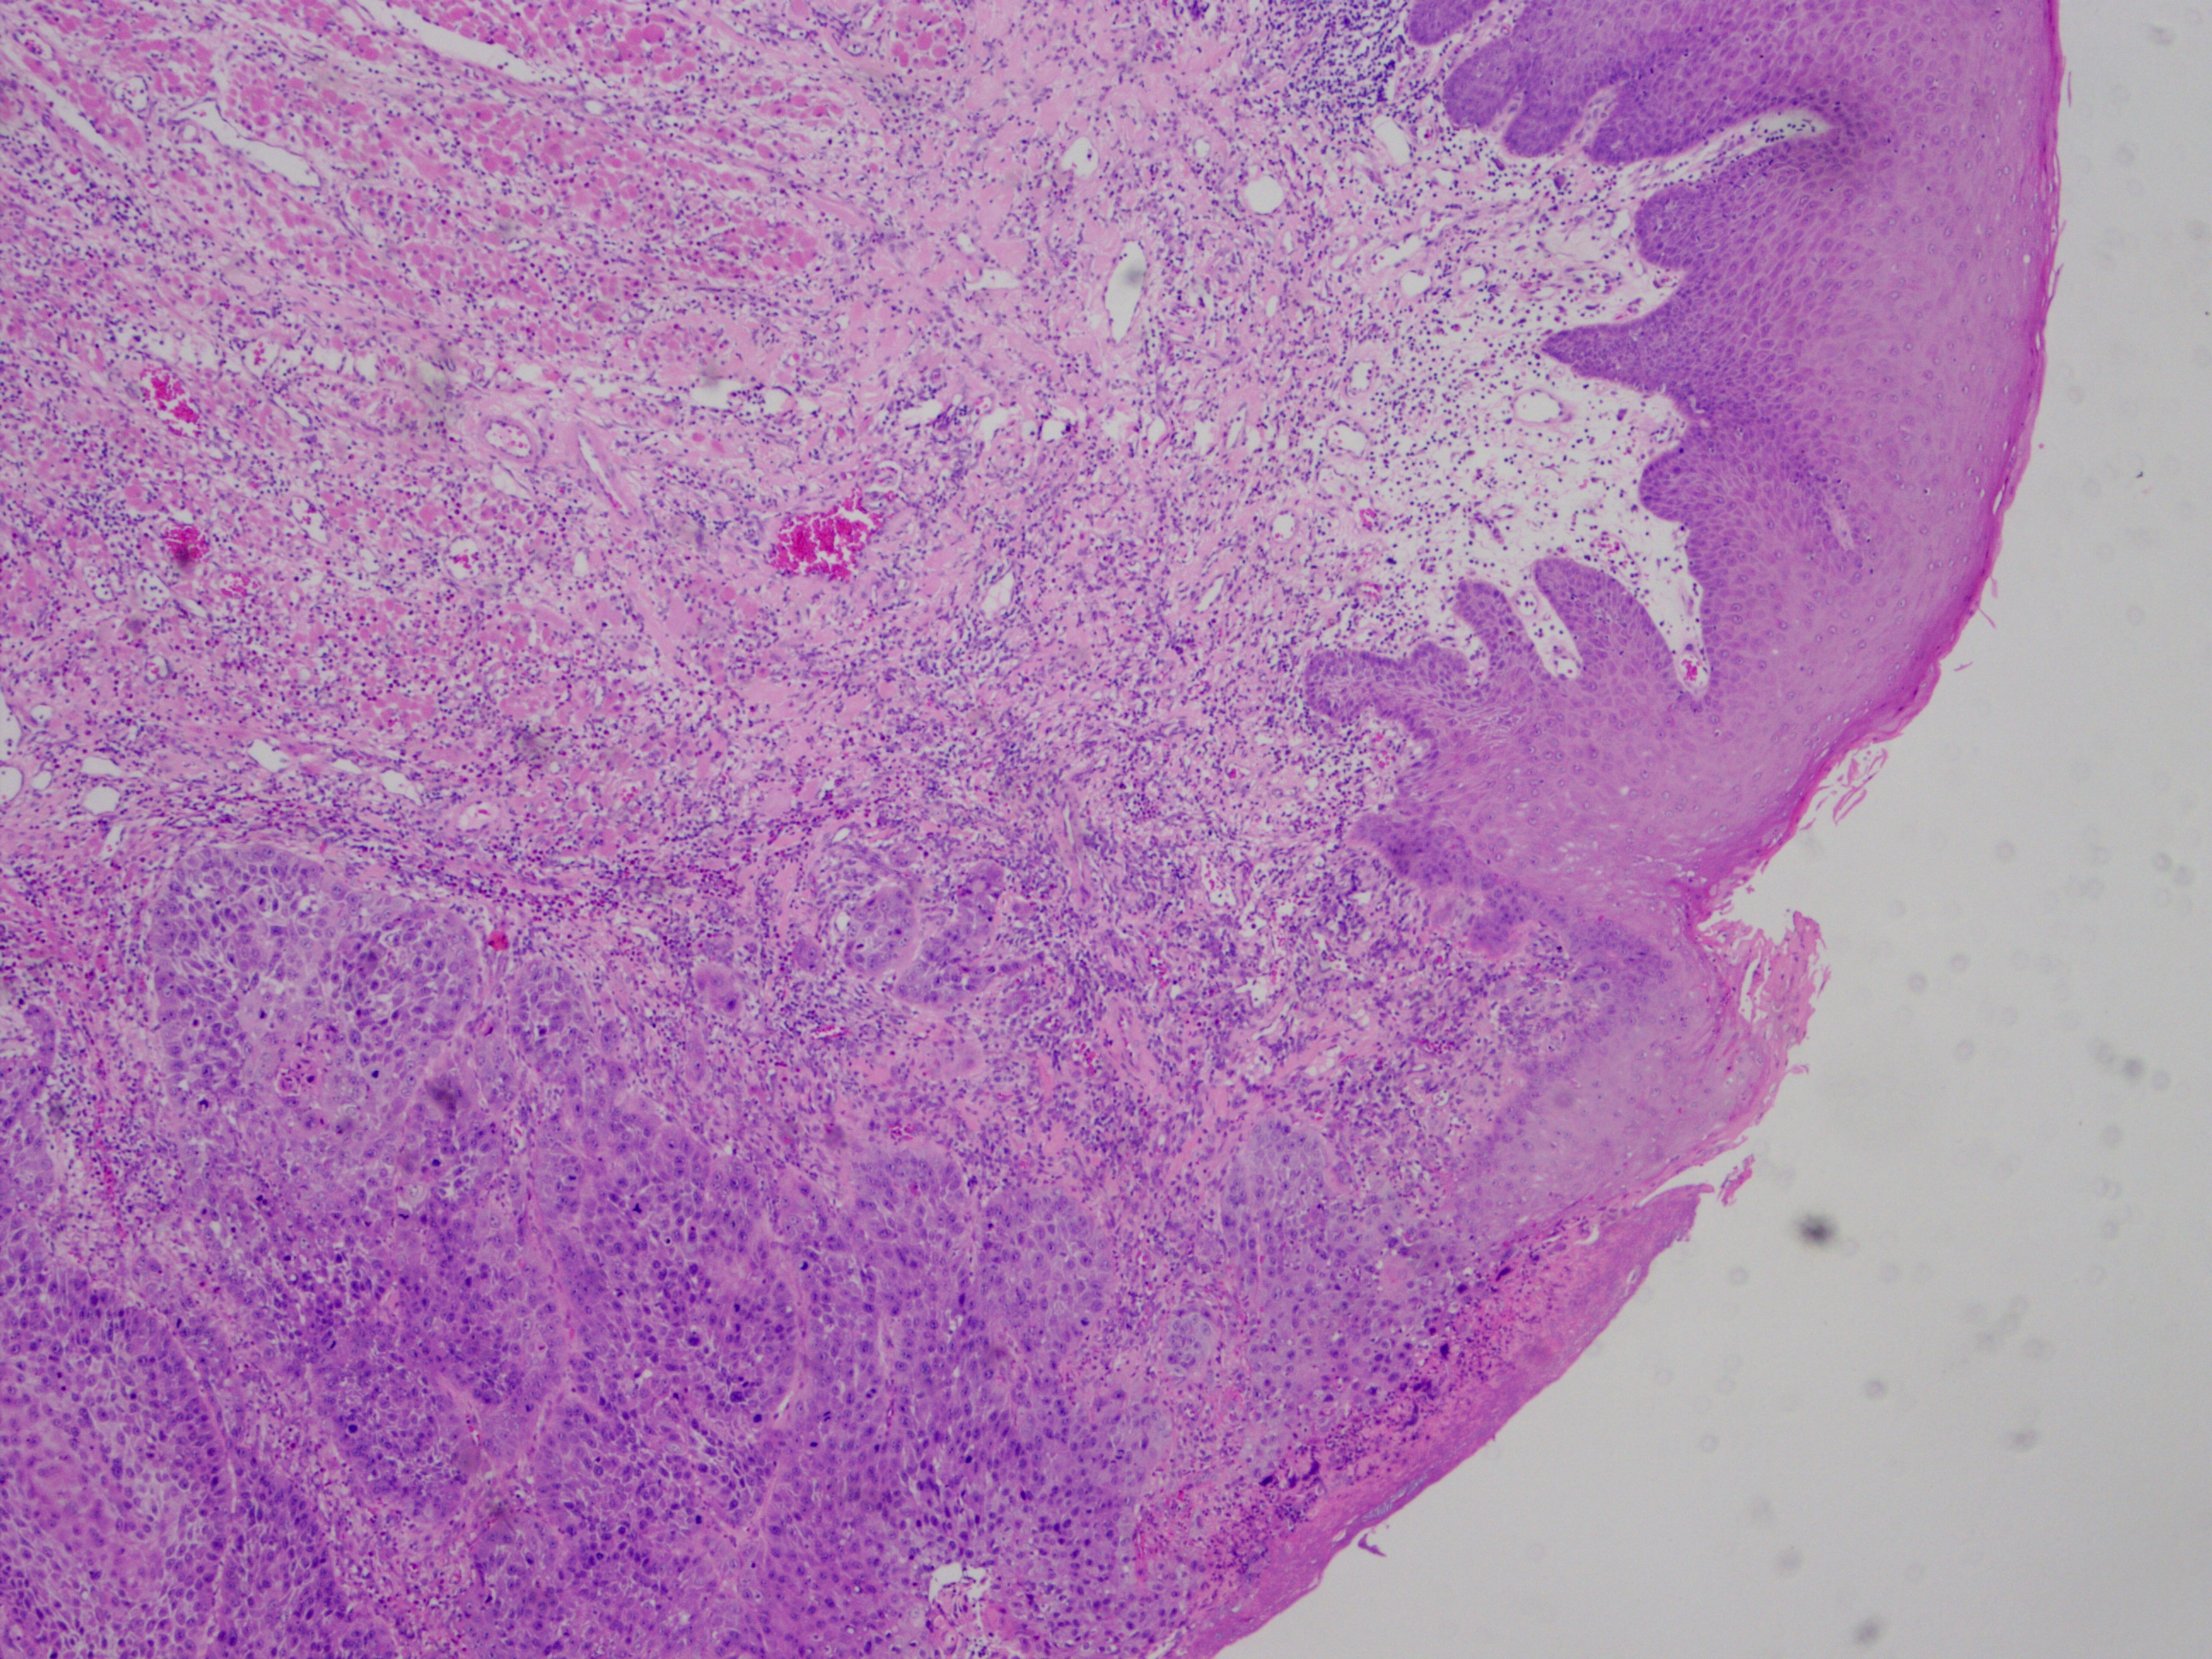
(H&E, original magnification ×40)
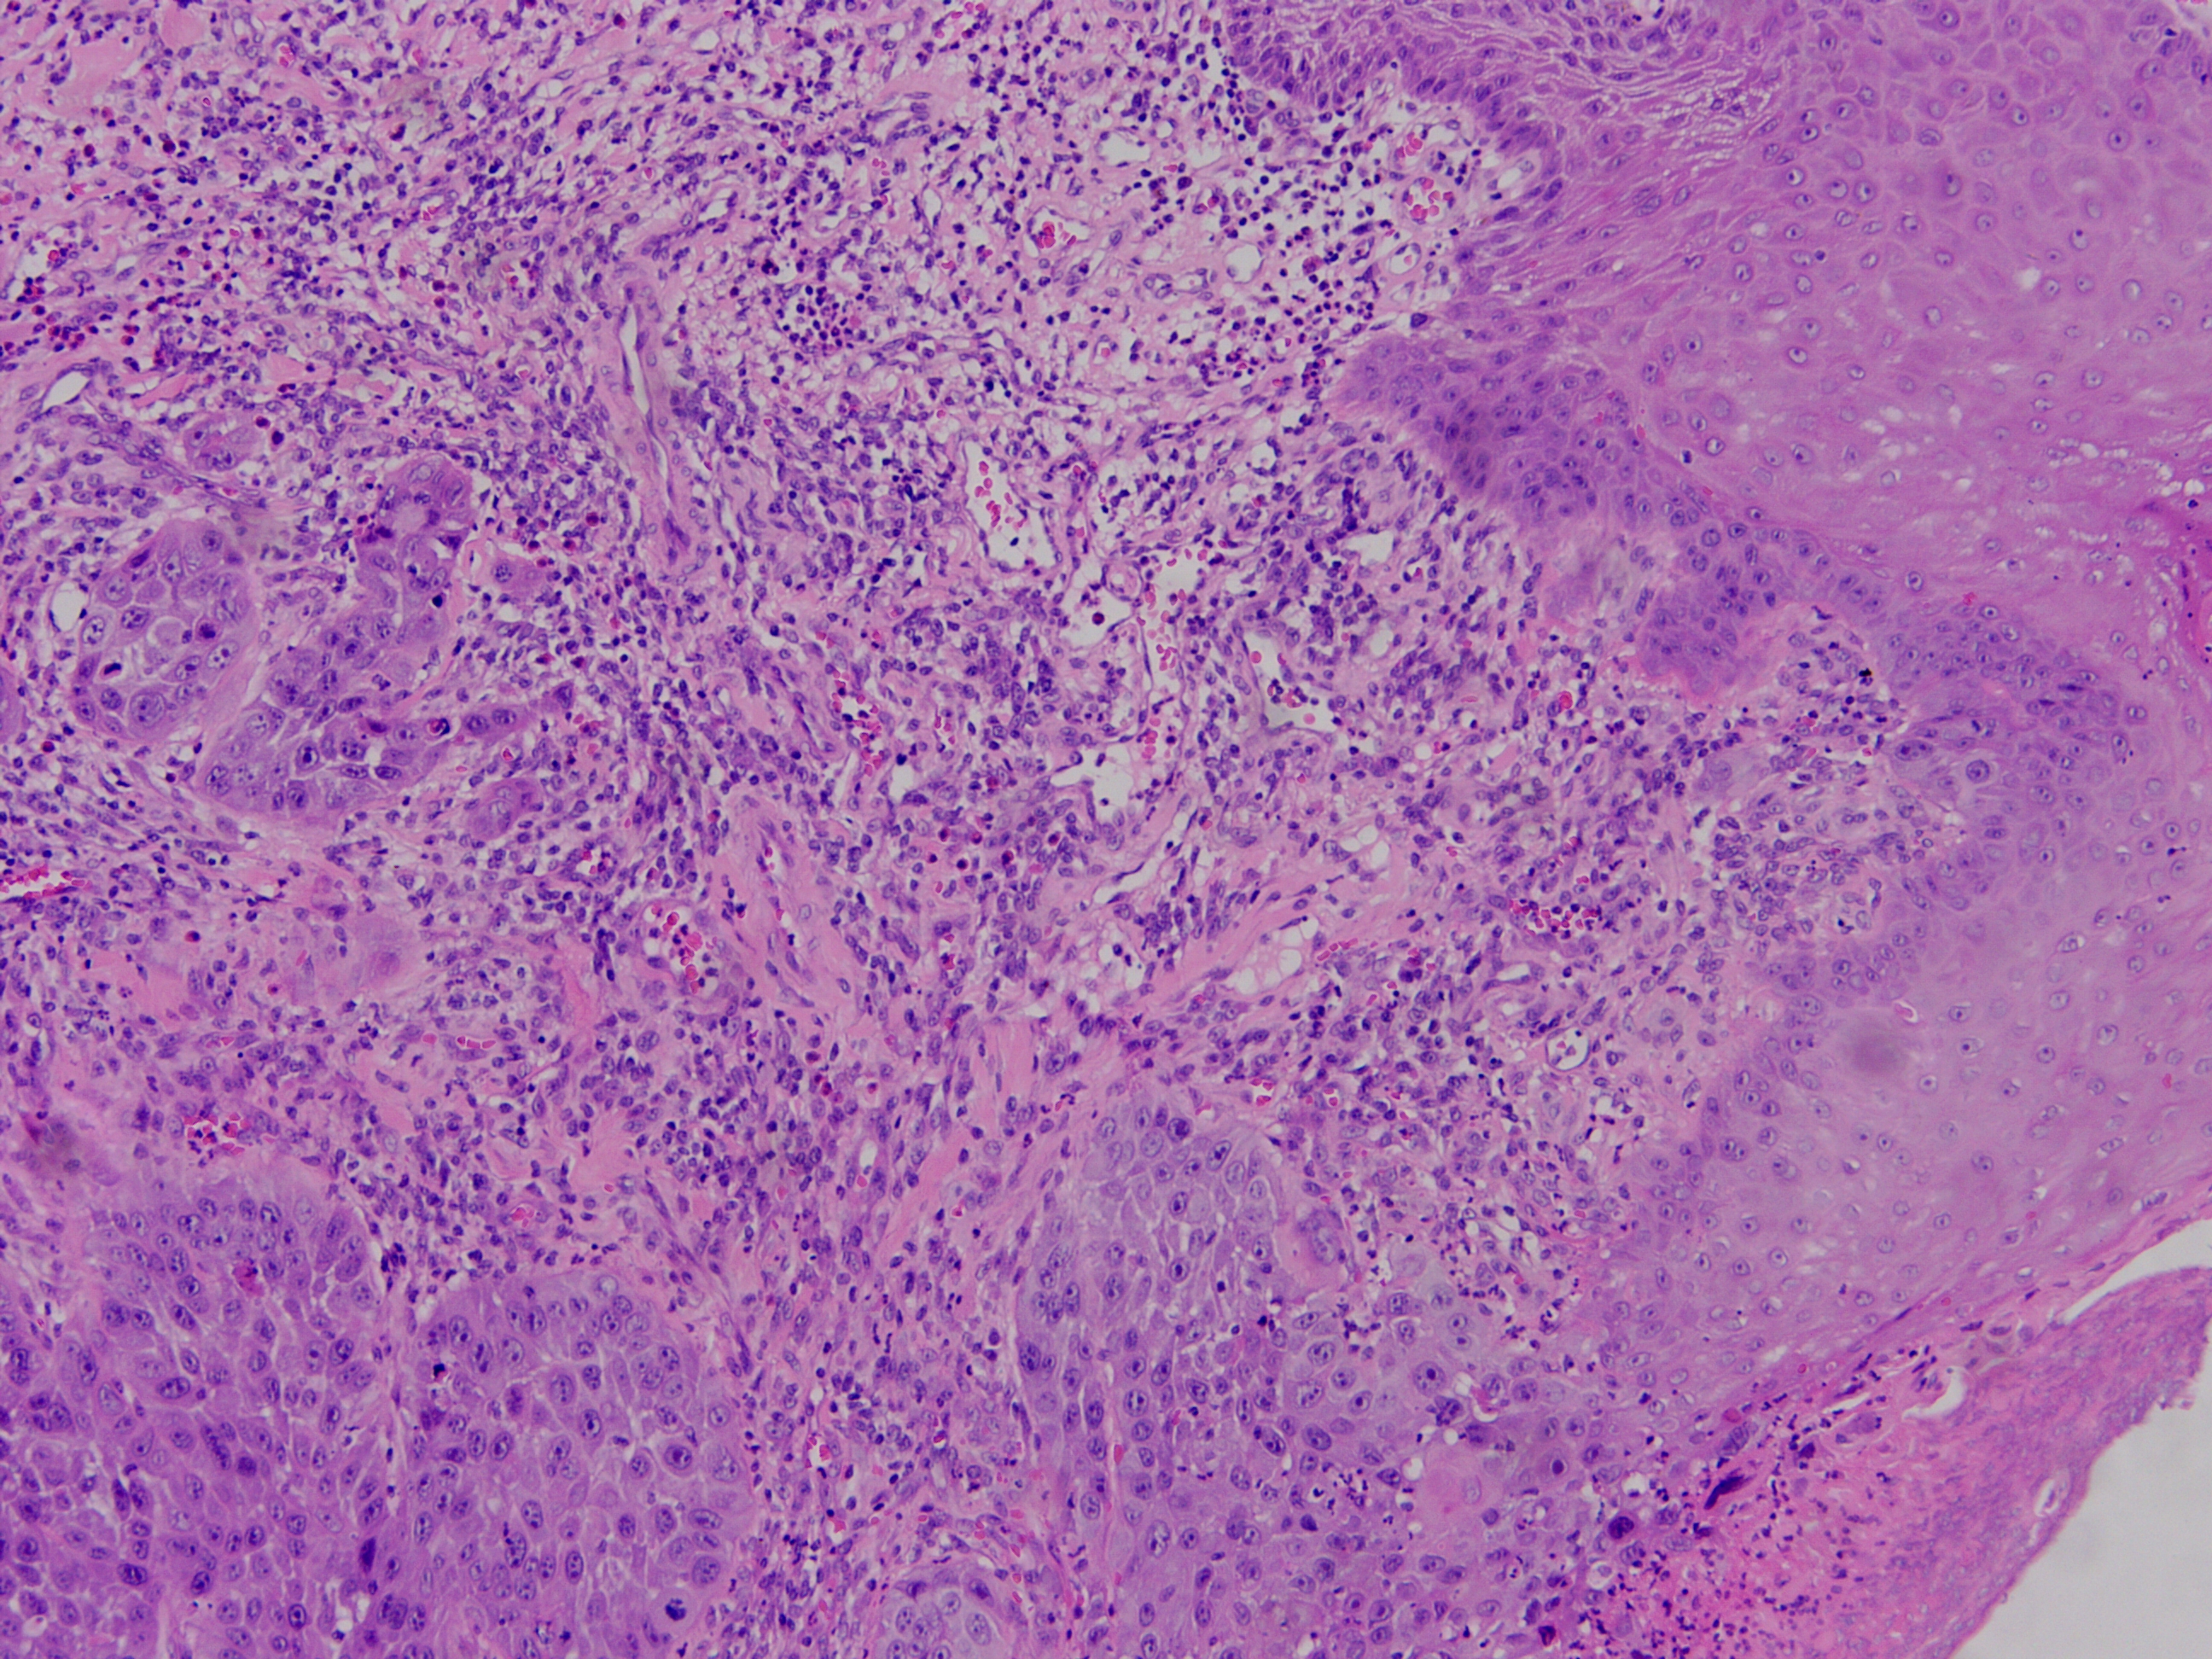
(H&E, original magnification ×100)
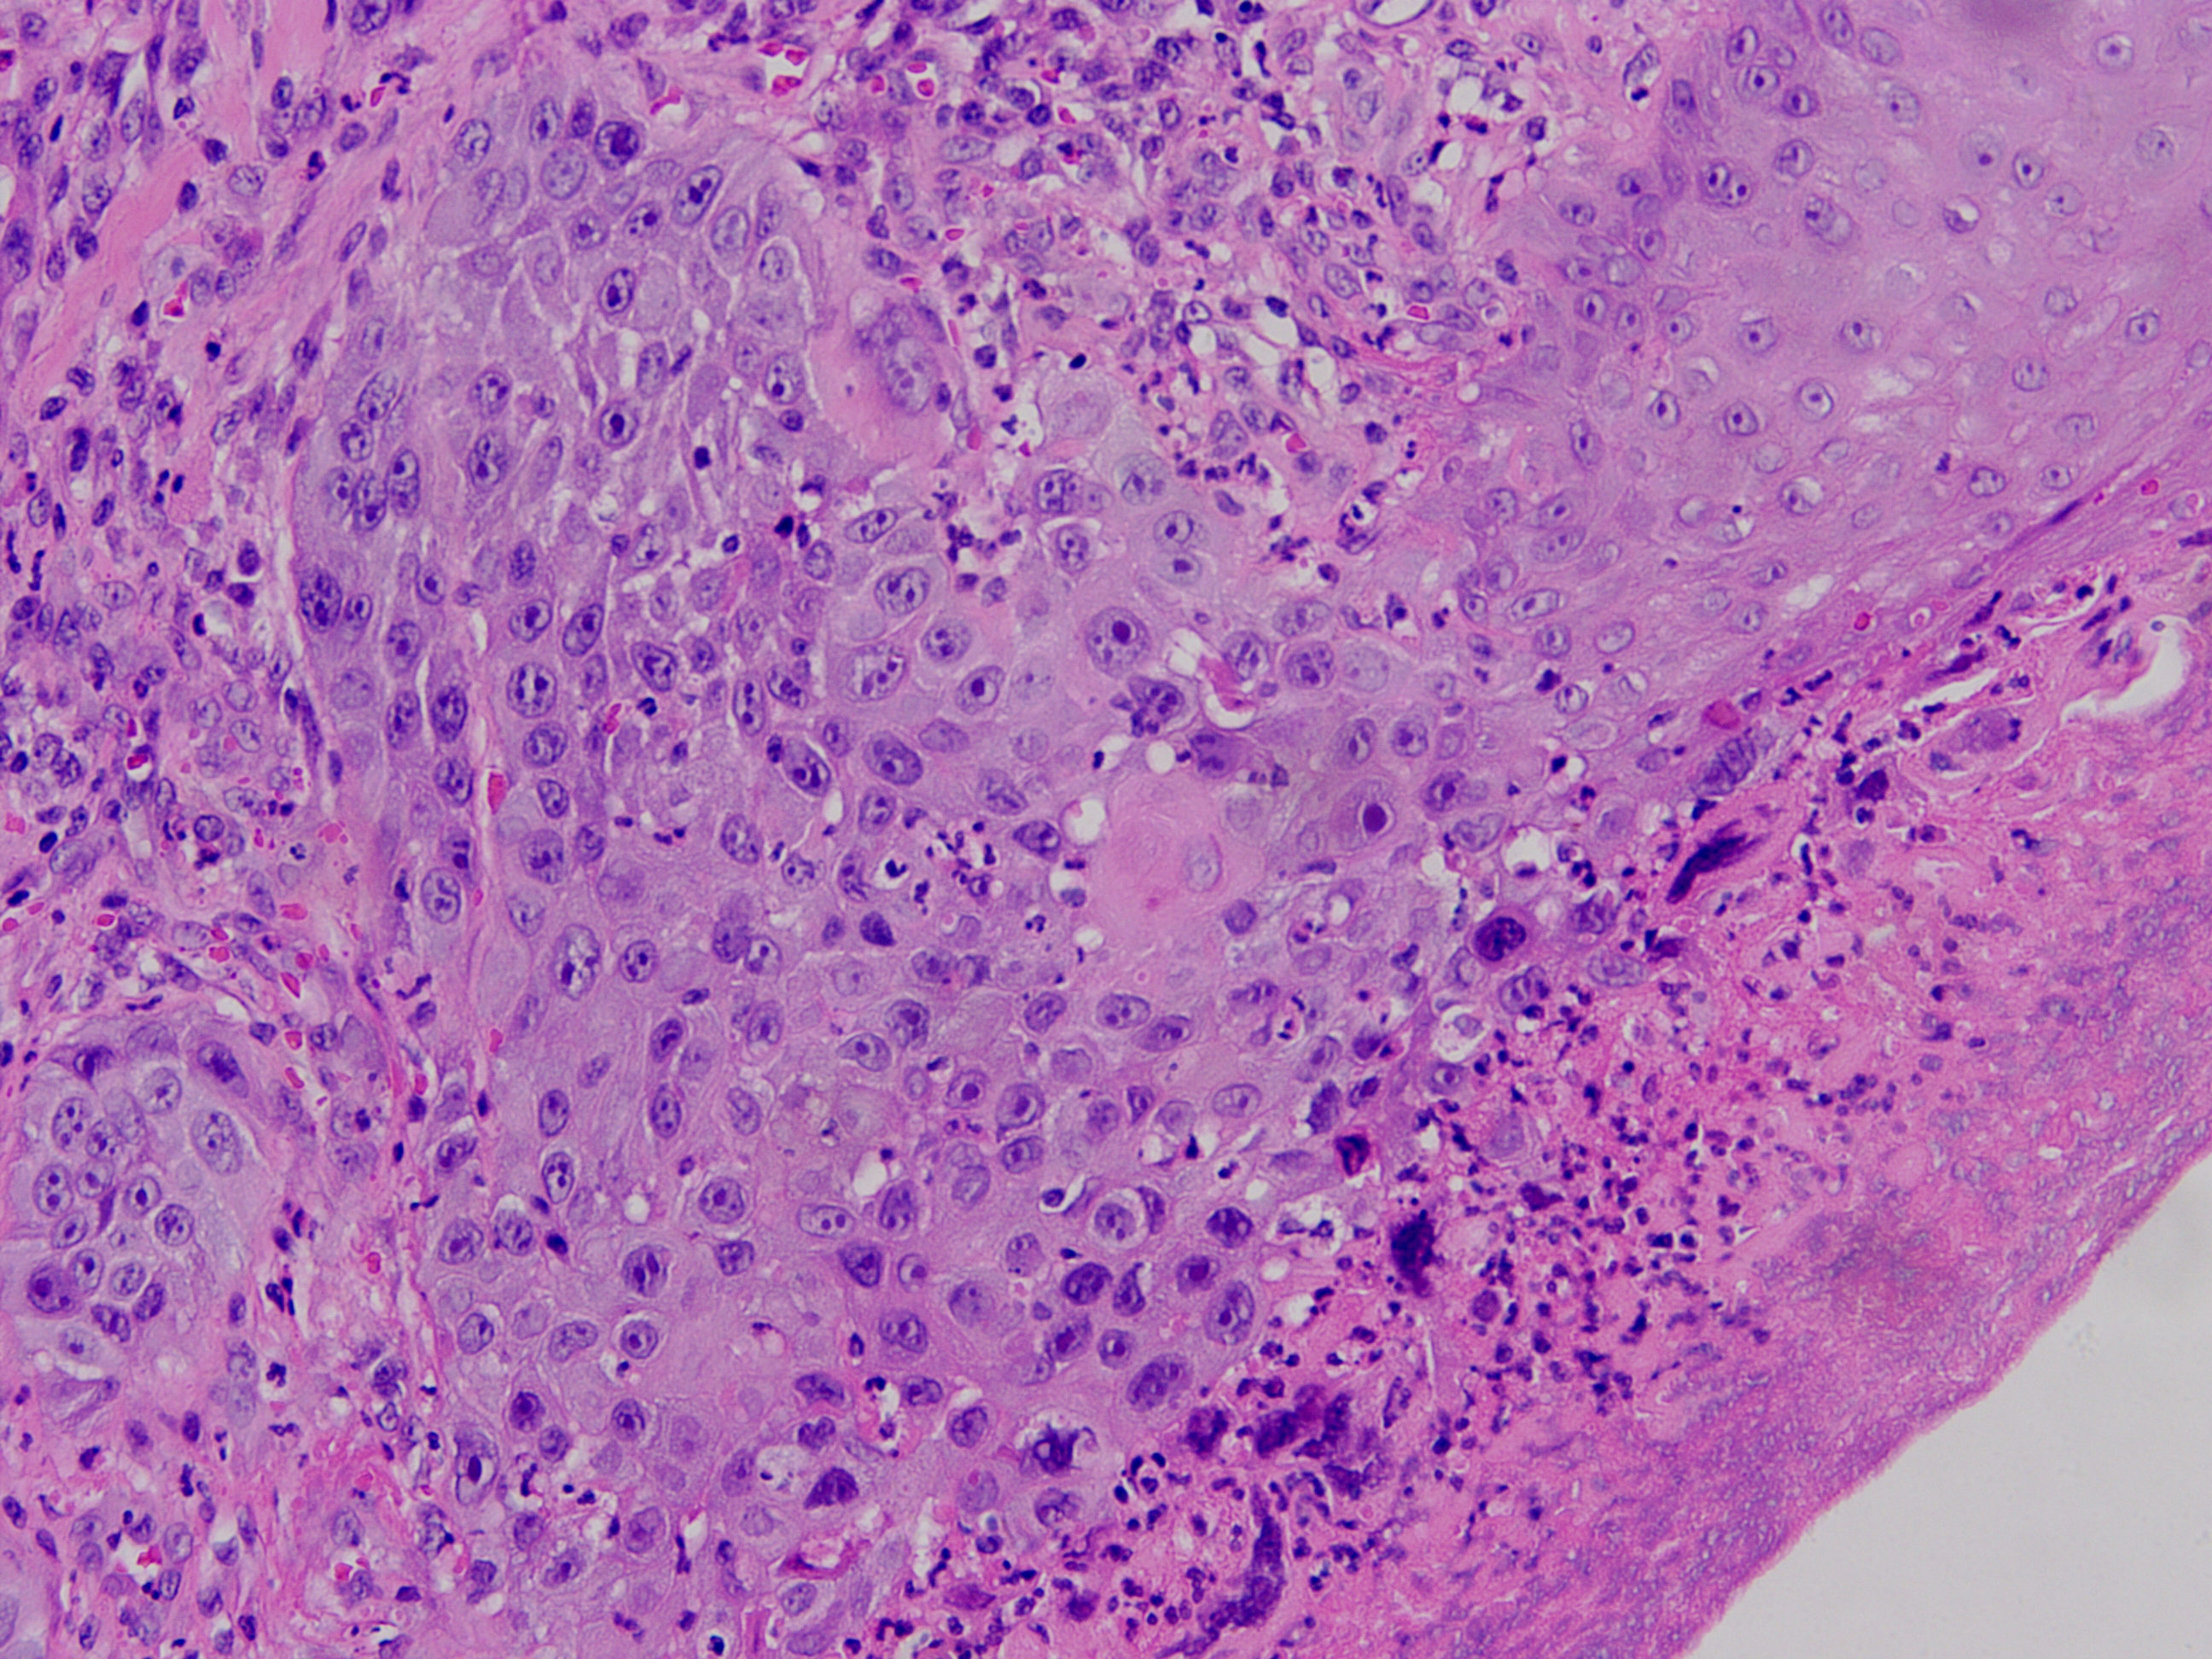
(H&E, original magnification ×200)
Paraffin section from the tongue, H&E: three microscope photos from the tumor.
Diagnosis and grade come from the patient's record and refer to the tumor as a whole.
Pathology gave a diagnosis of squamous cell carcinoma (SCC), moderately differentiated.